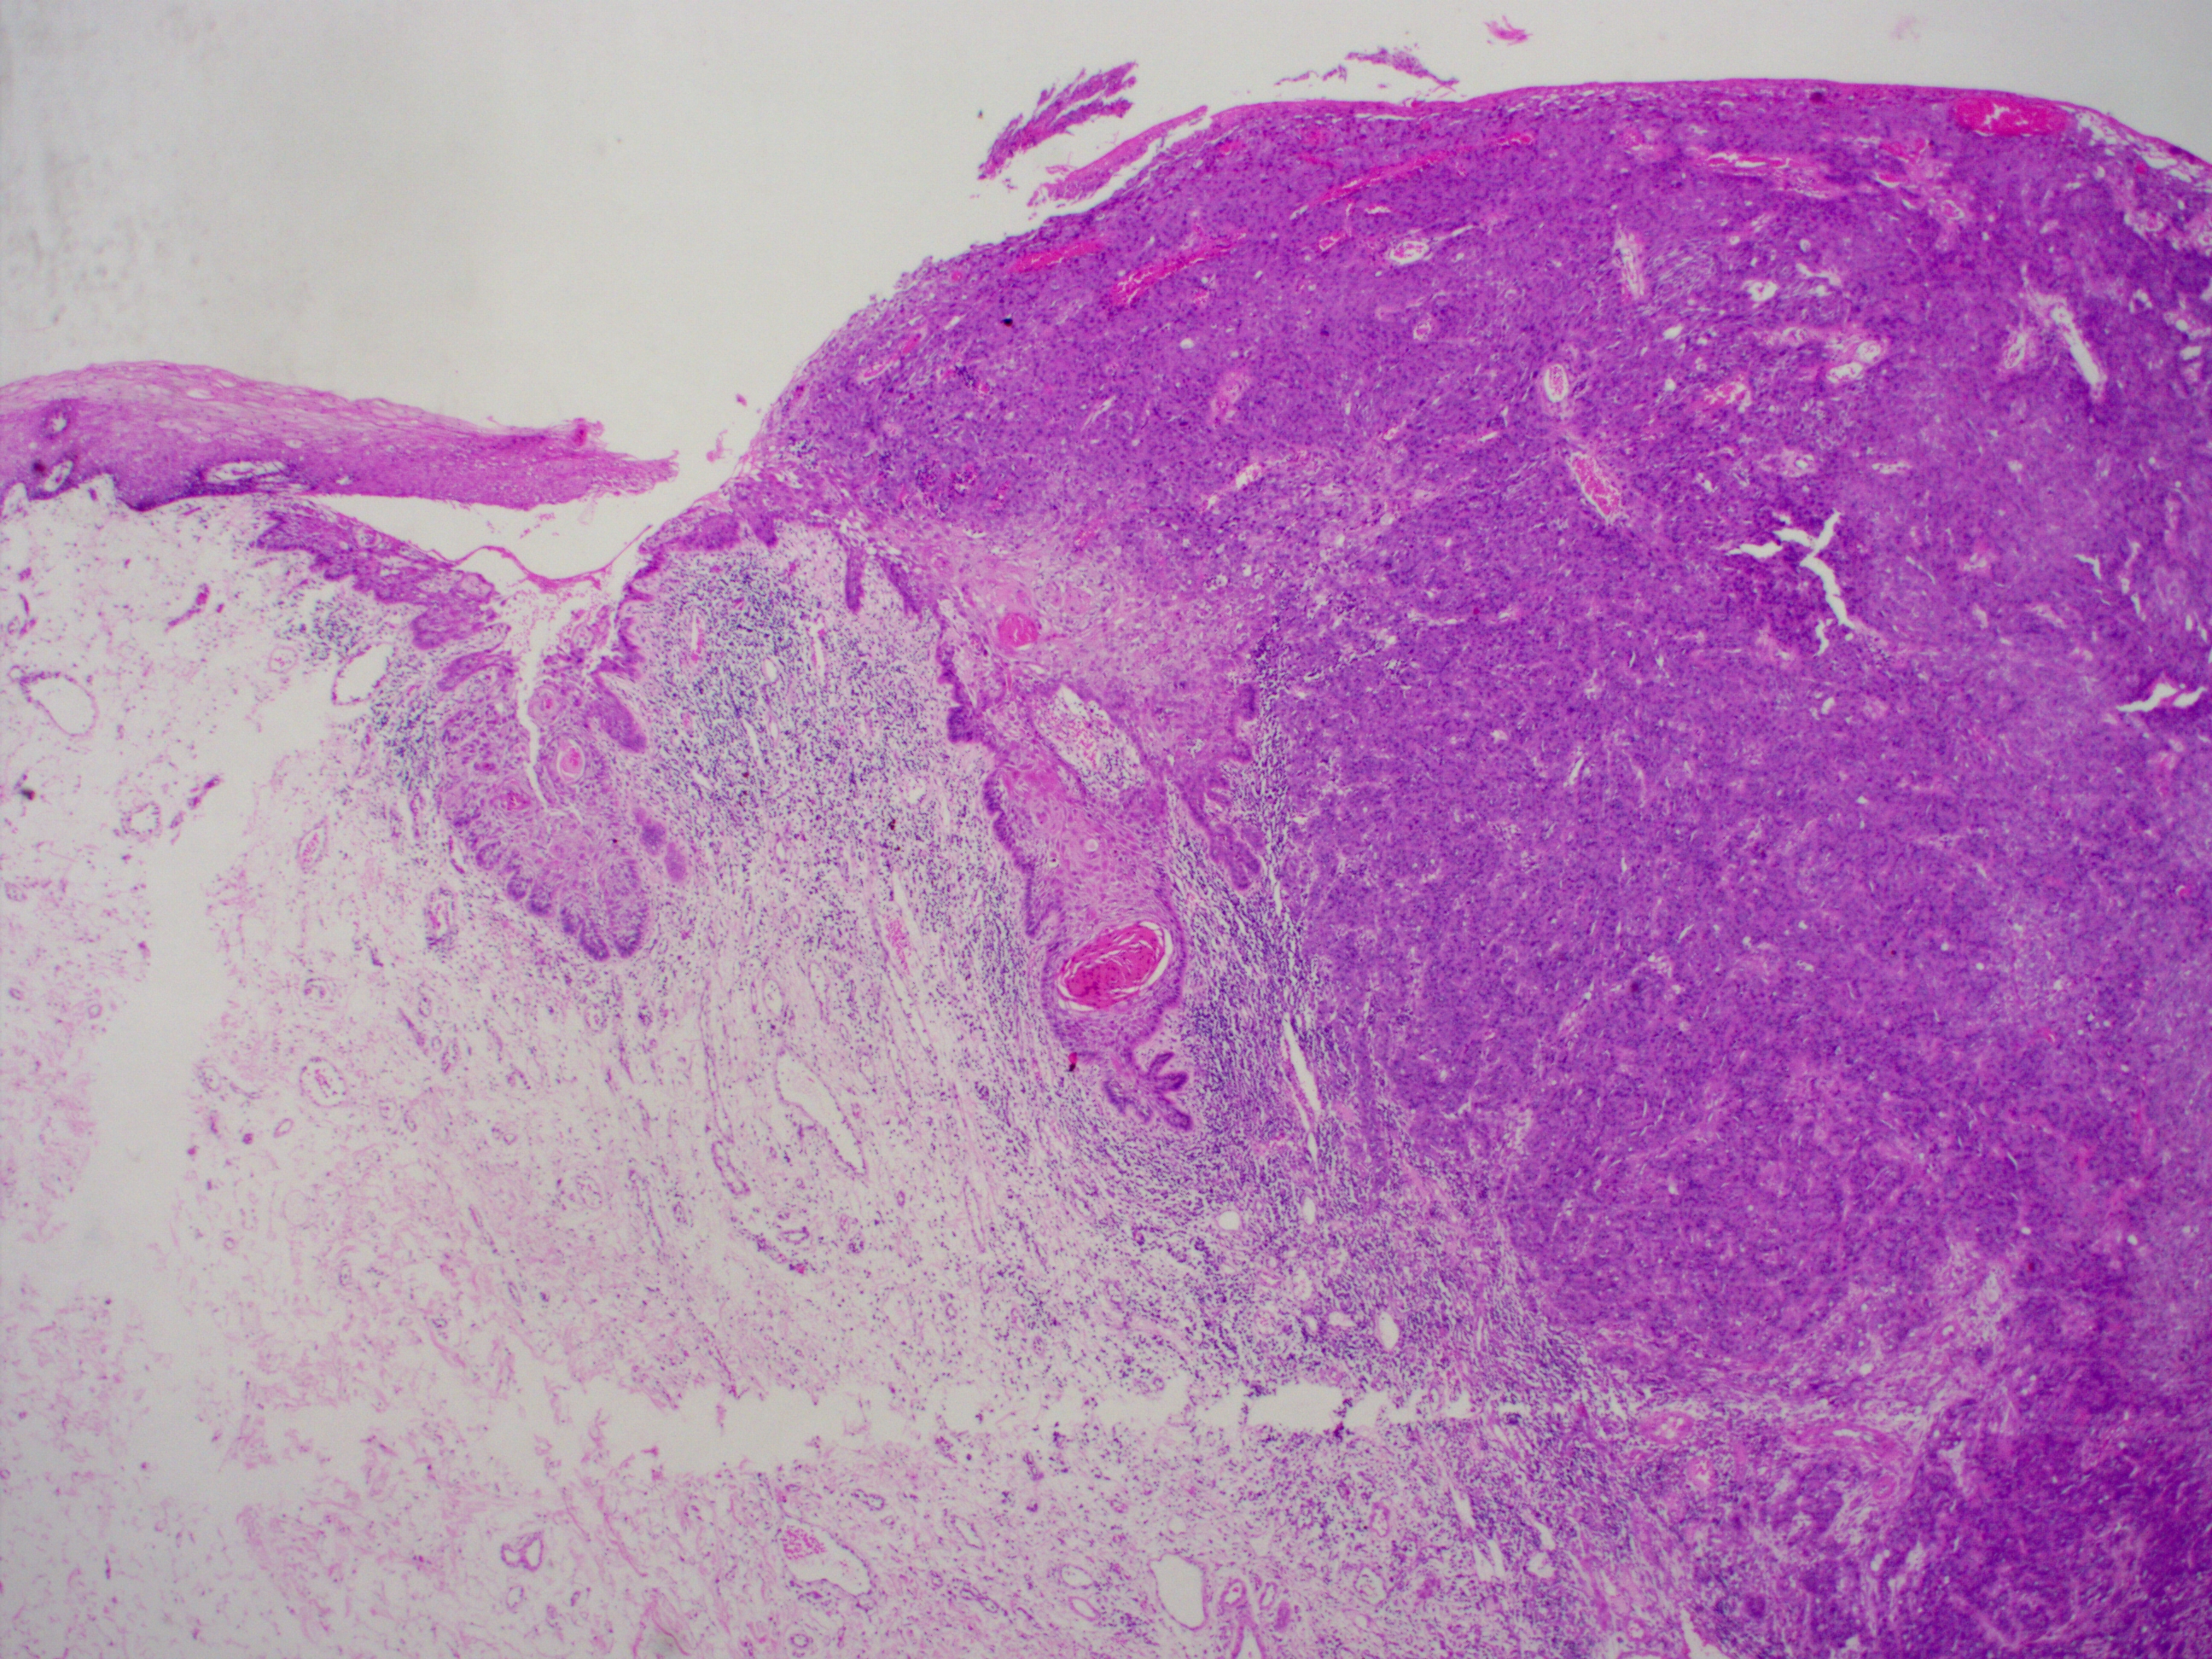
Above: original magnification x20.
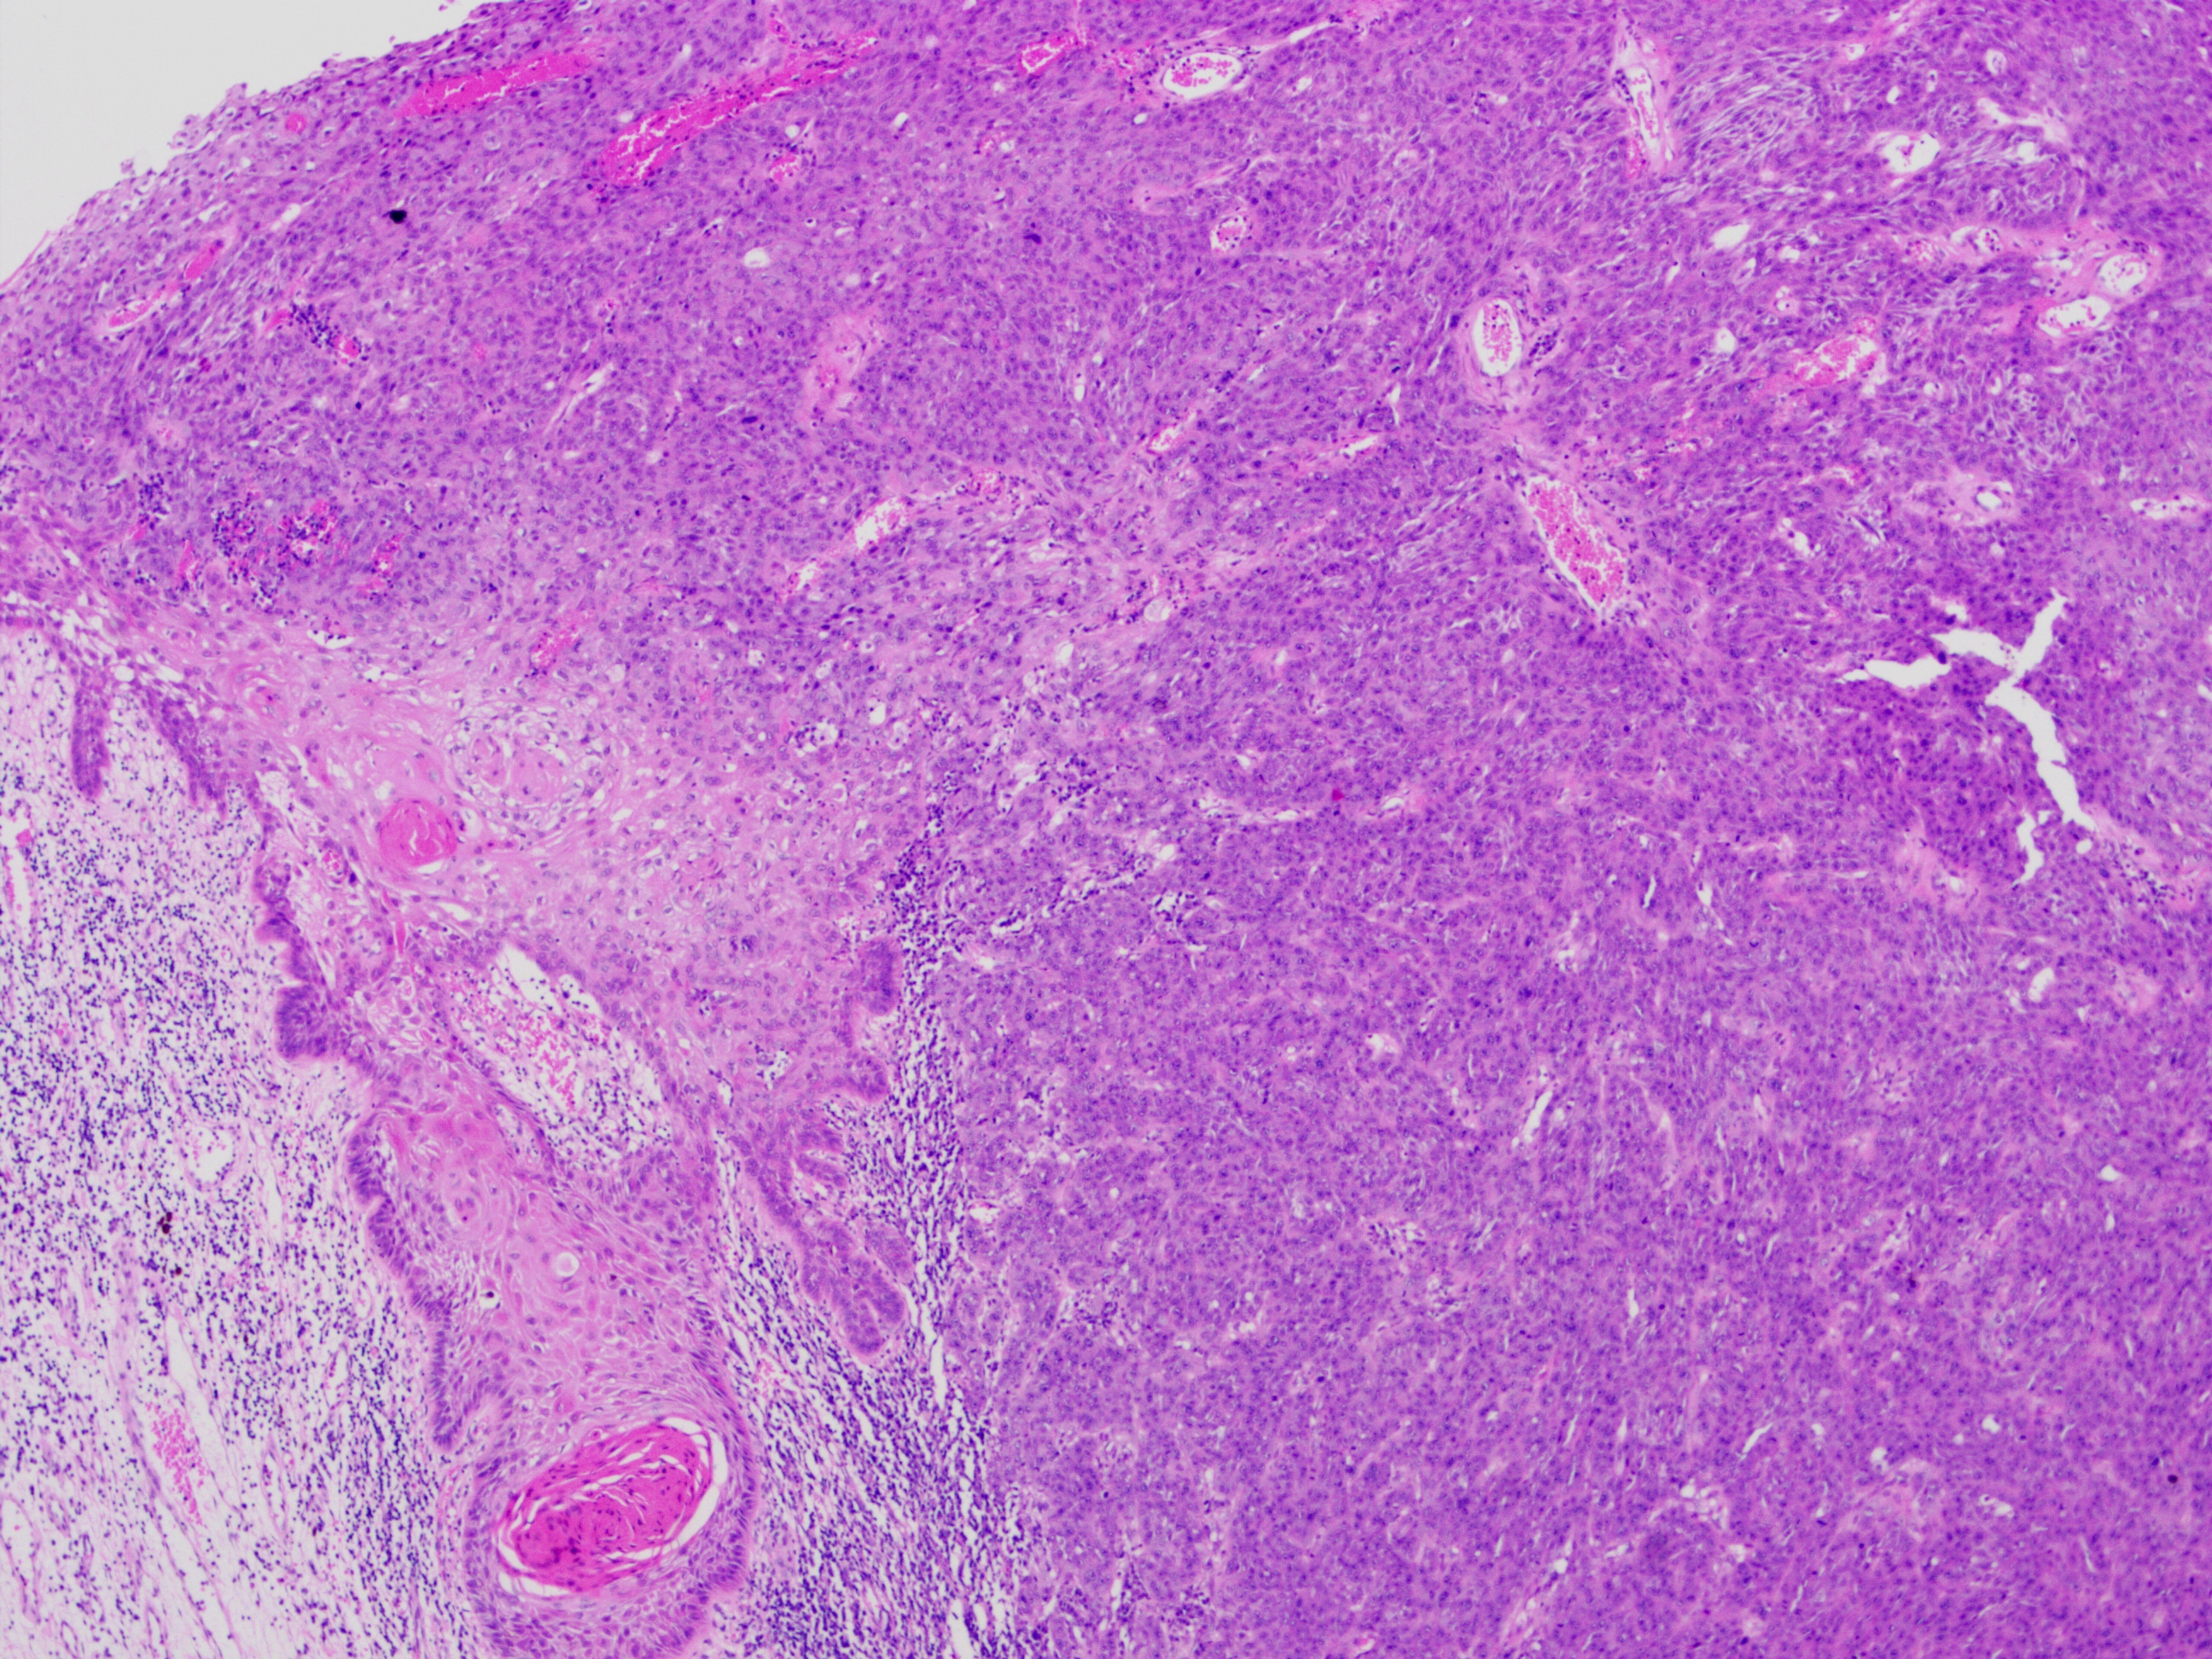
Above: original magnification x40.
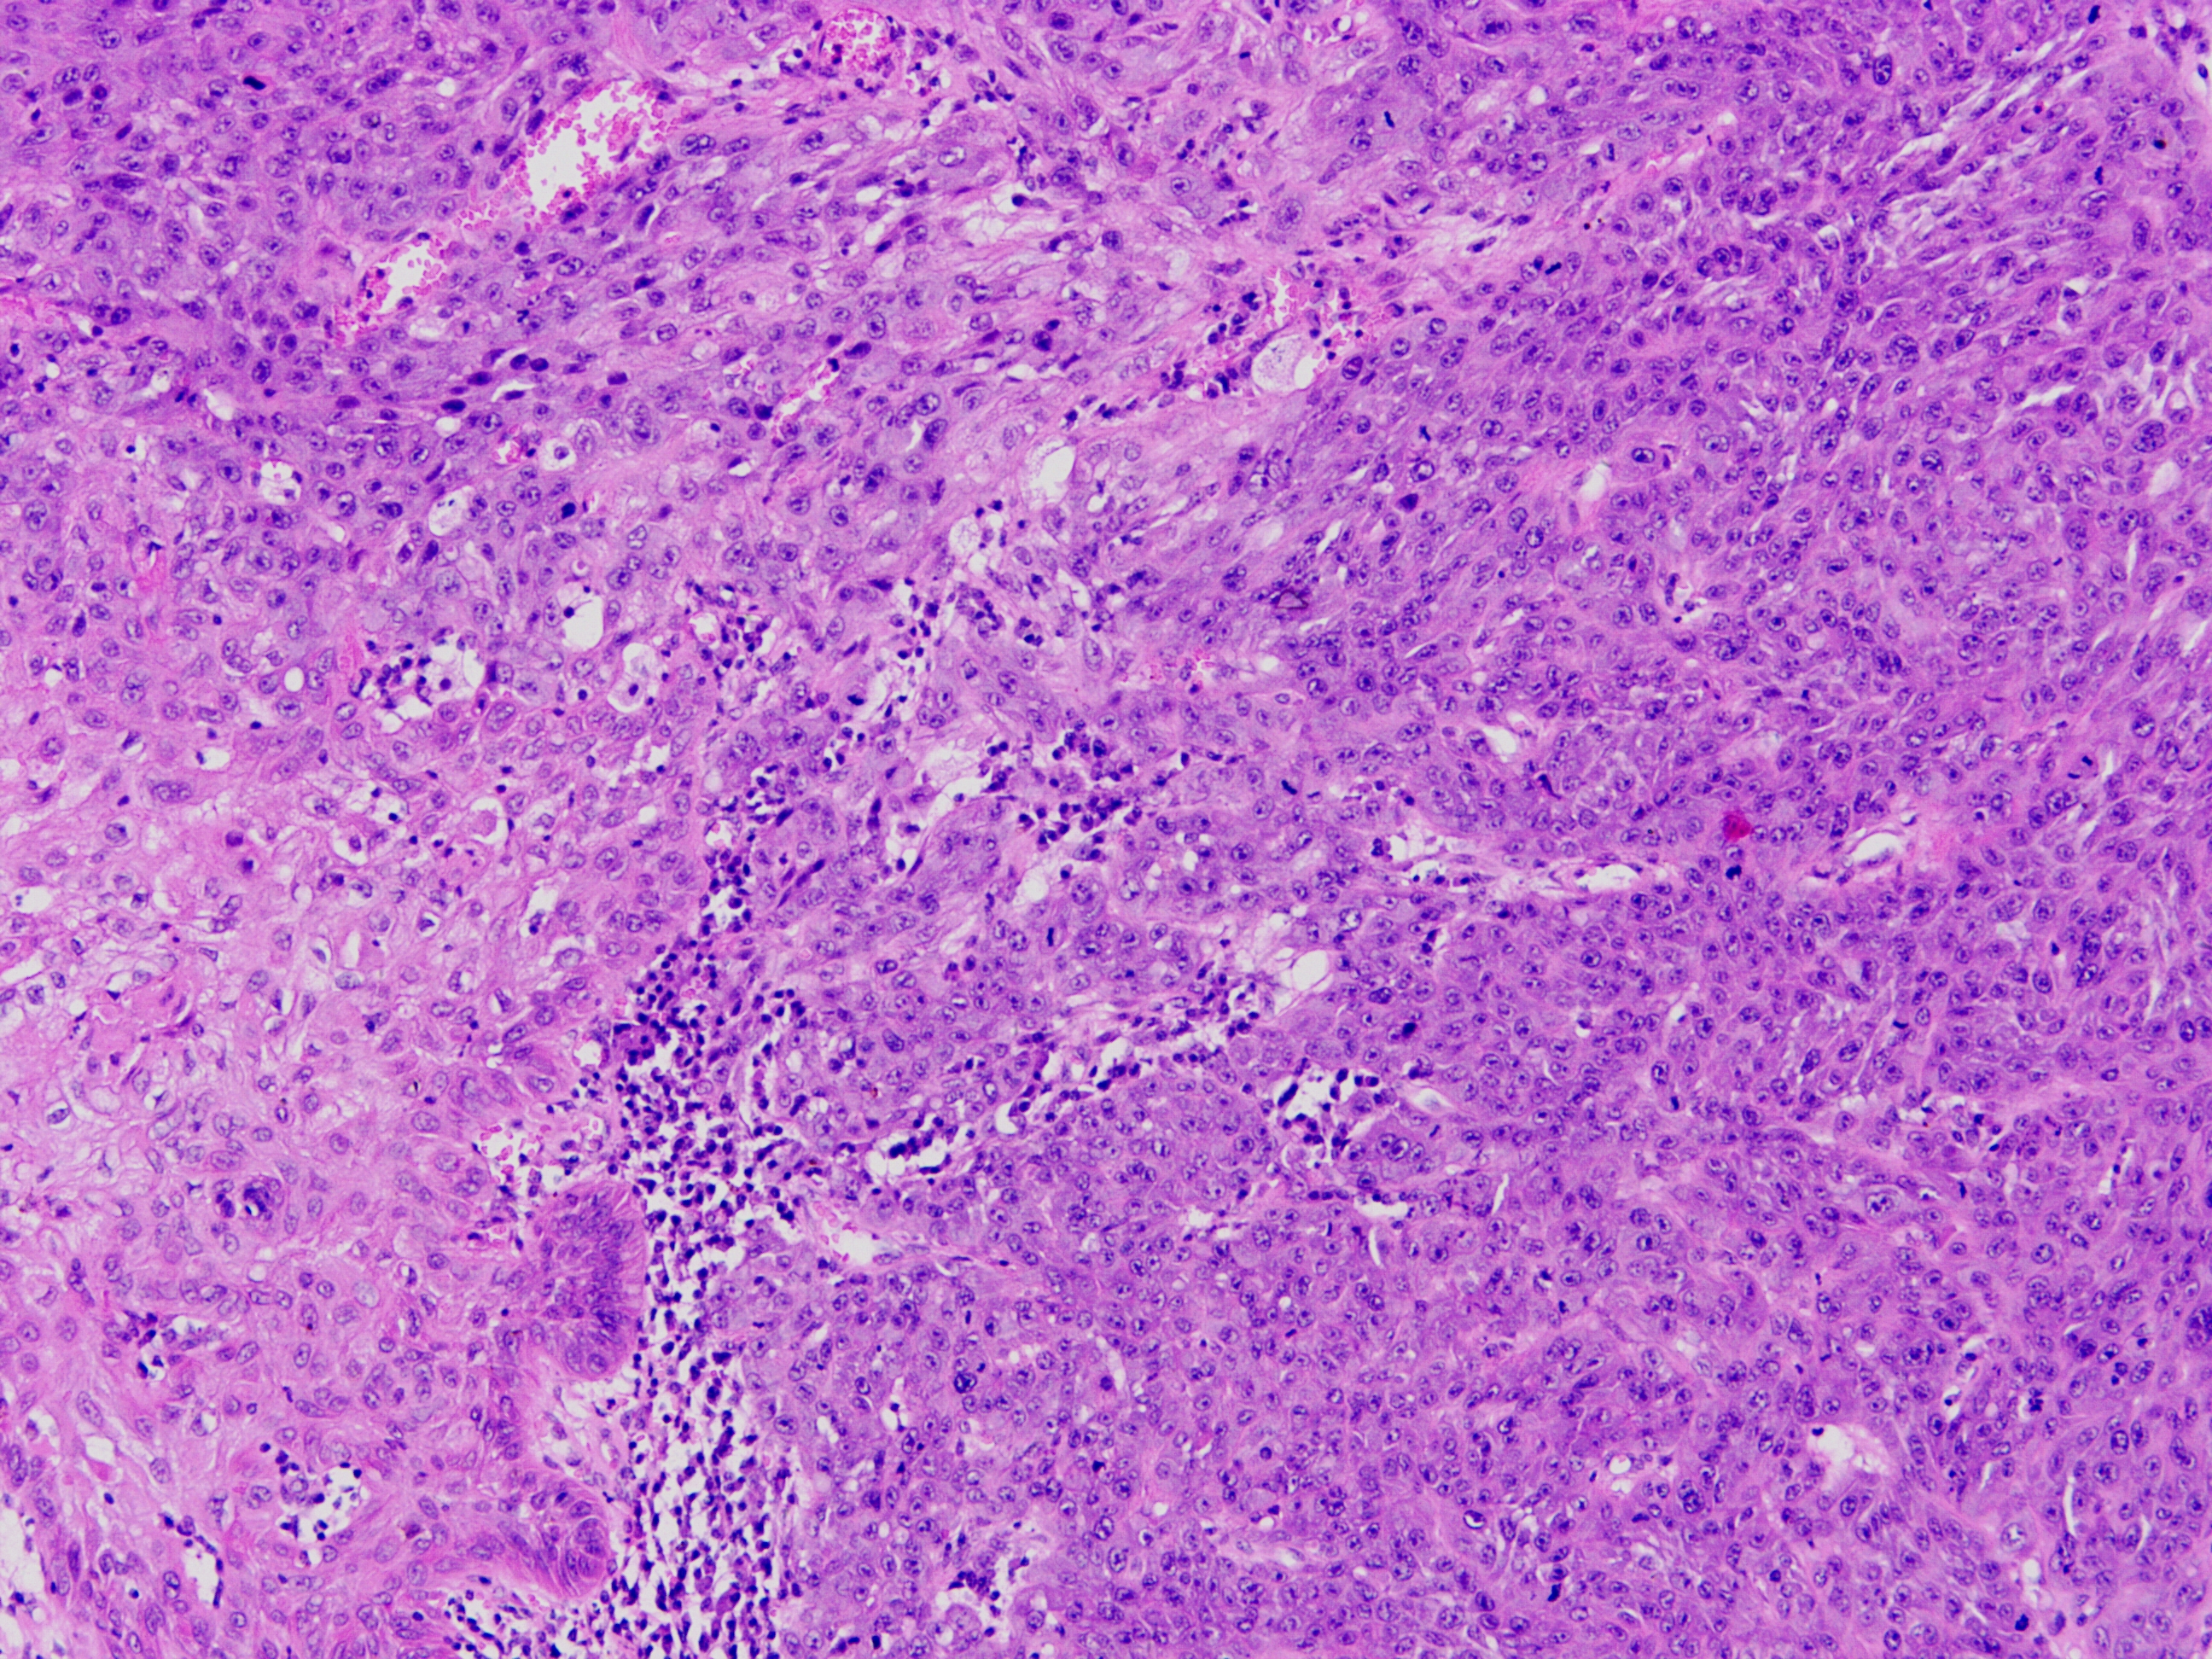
Above: original magnification x100.
H&E section from the gingiva or jaw showing the lesion.
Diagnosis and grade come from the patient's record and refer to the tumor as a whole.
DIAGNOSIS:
Squamous cell carcinoma (SCC), moderately differentiated.